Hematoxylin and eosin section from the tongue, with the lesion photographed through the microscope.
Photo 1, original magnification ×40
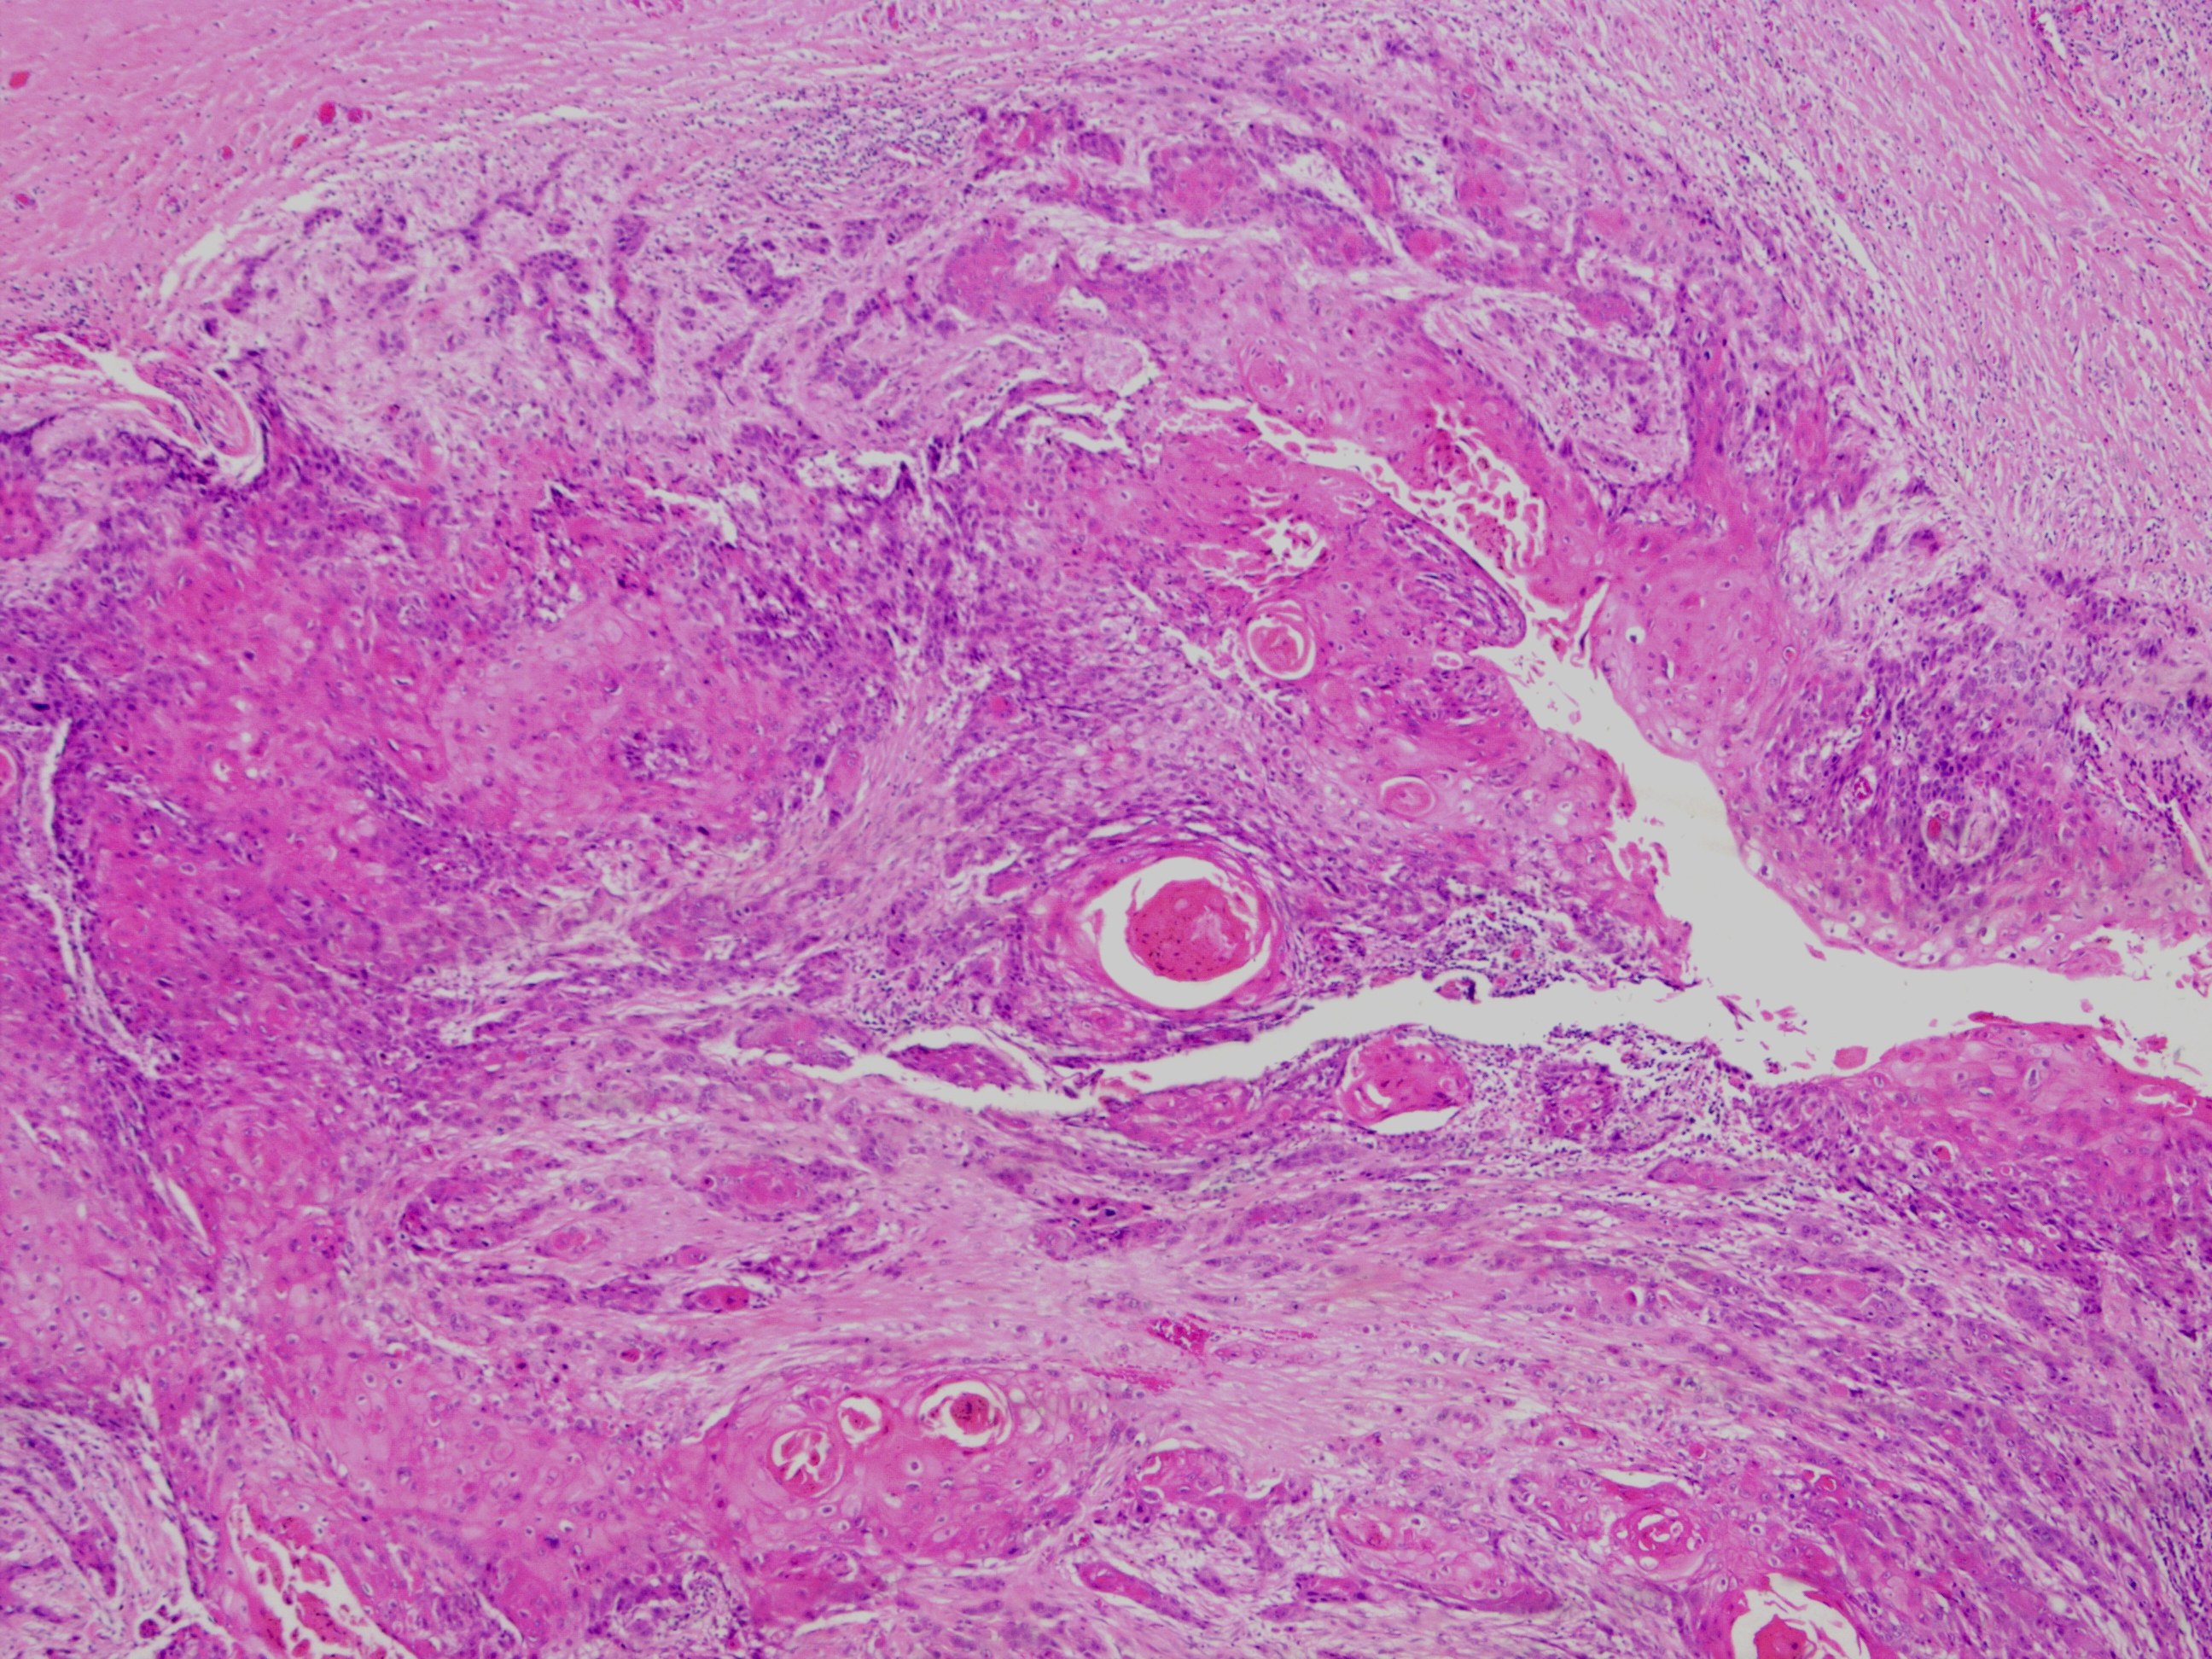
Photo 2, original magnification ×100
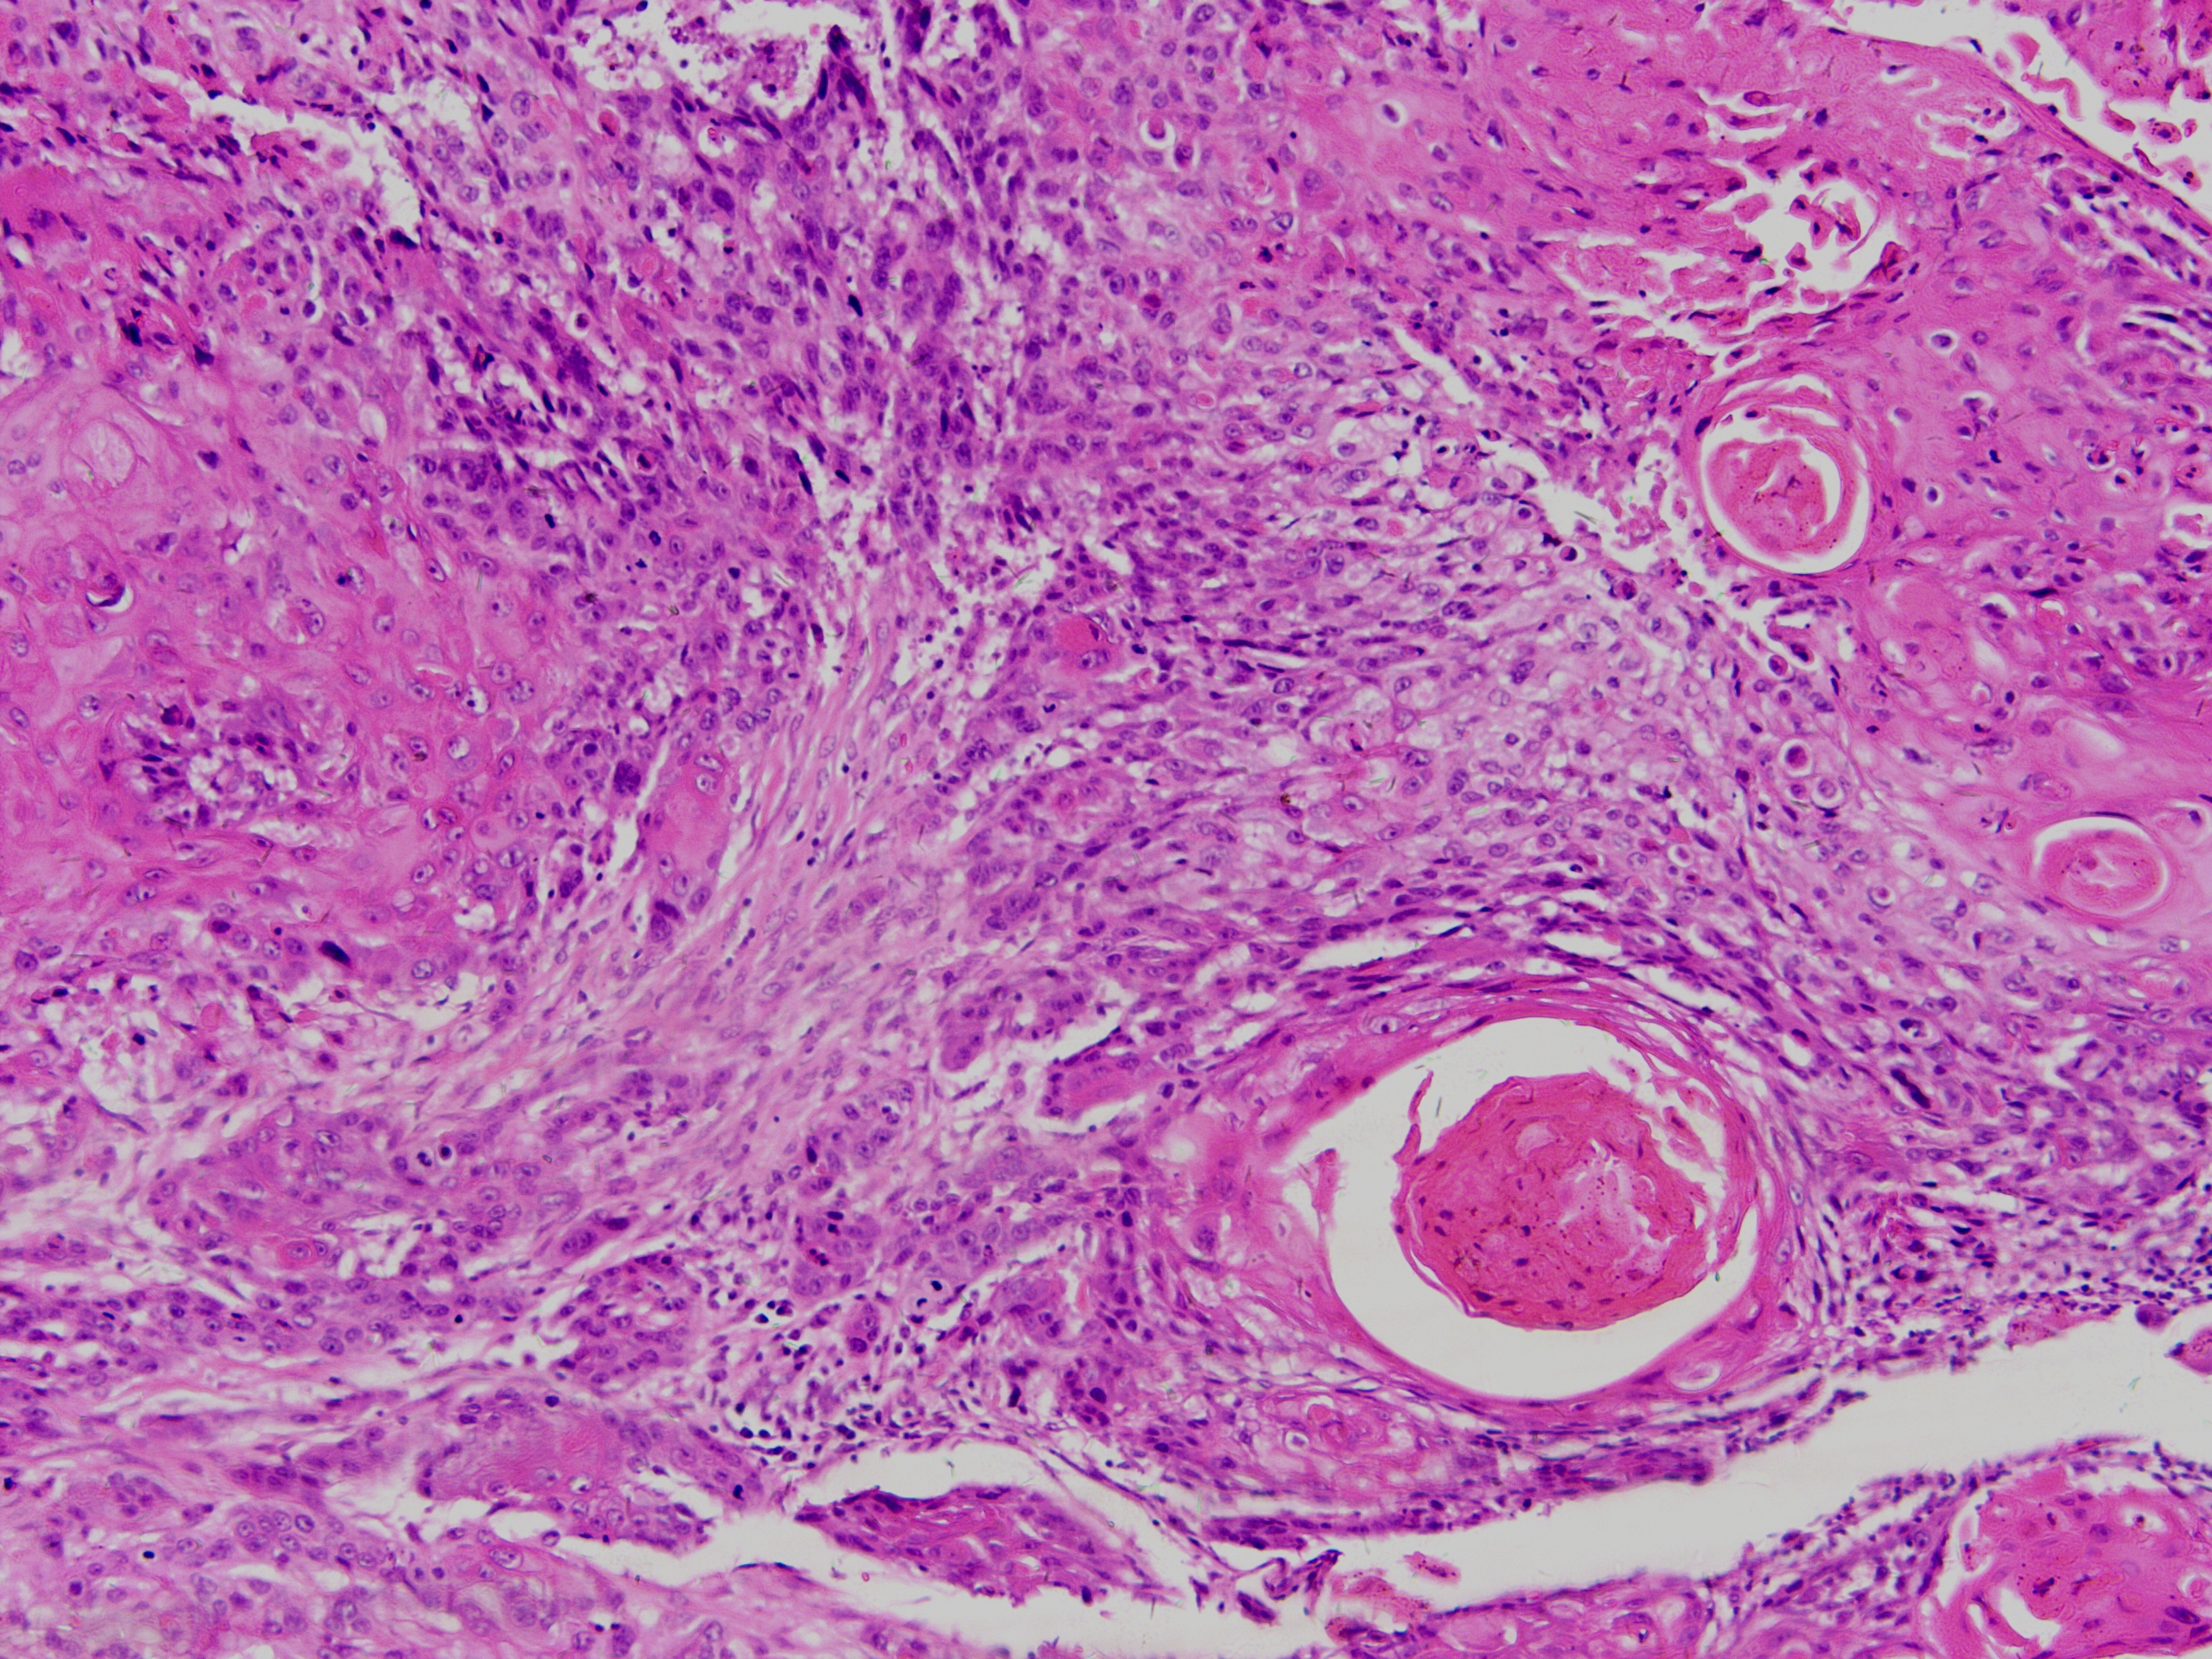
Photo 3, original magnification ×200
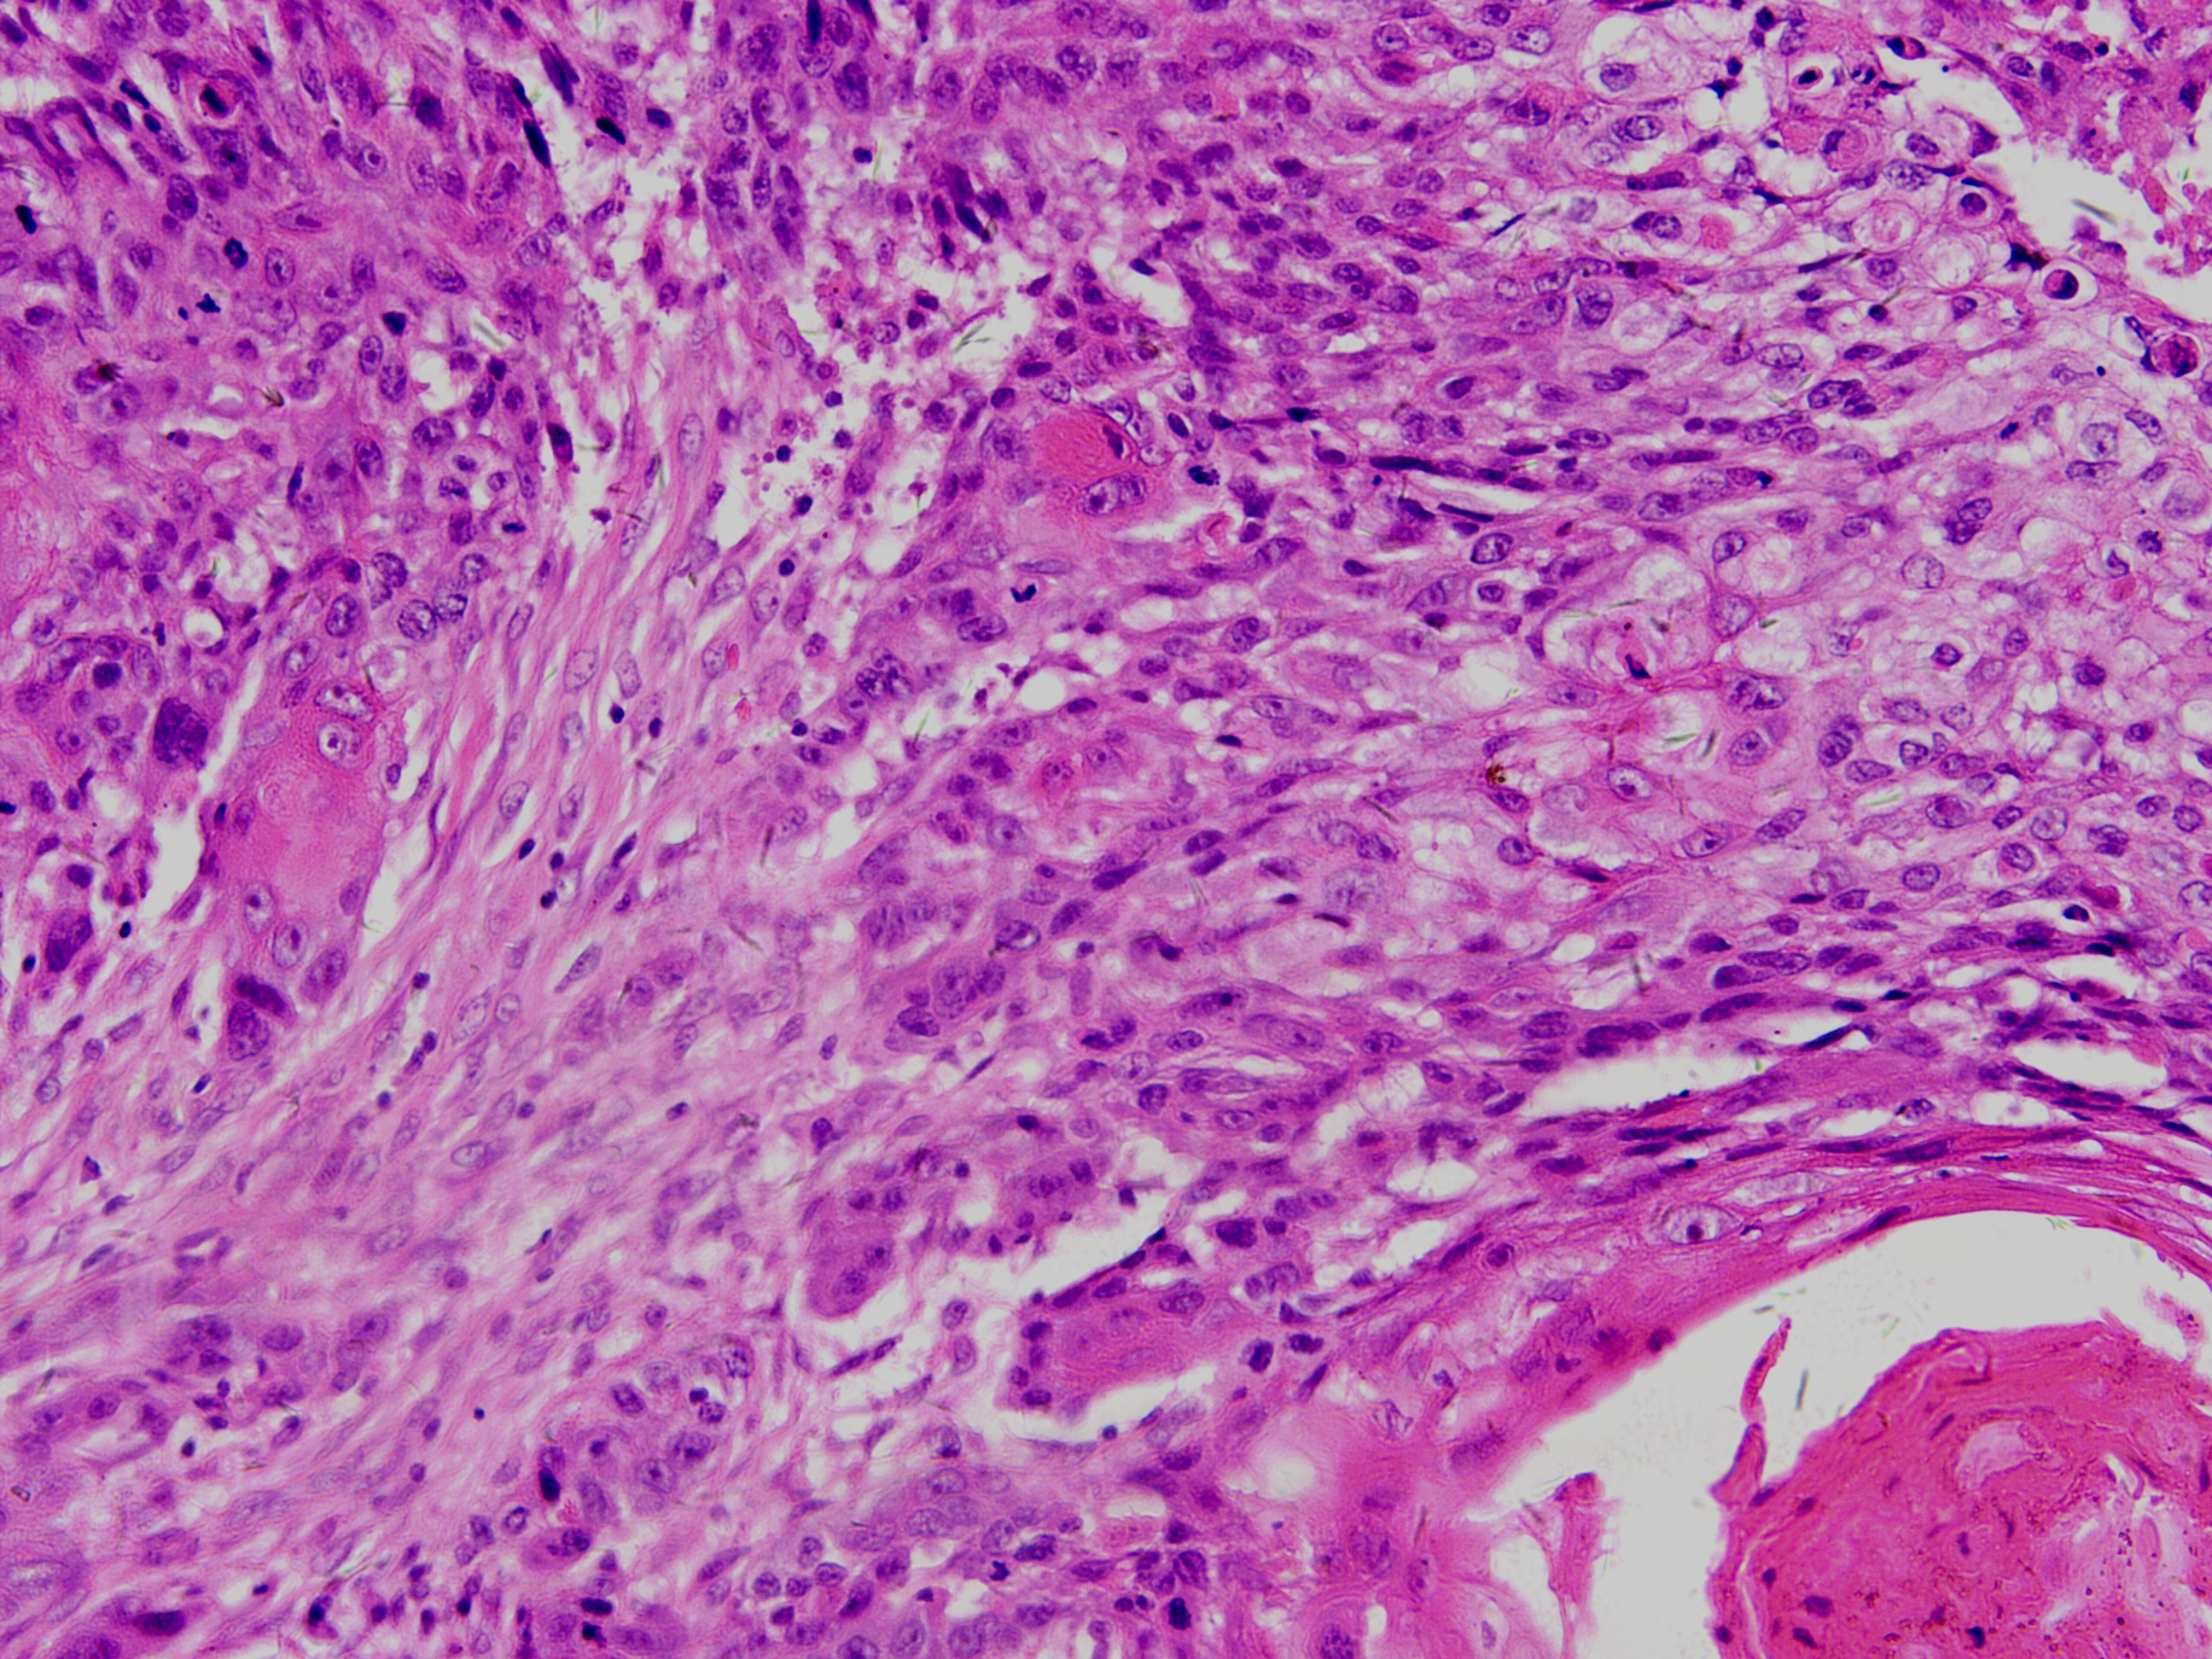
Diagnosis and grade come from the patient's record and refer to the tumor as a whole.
Diagnosis: squamous cell carcinoma
Differentiation: well differentiated